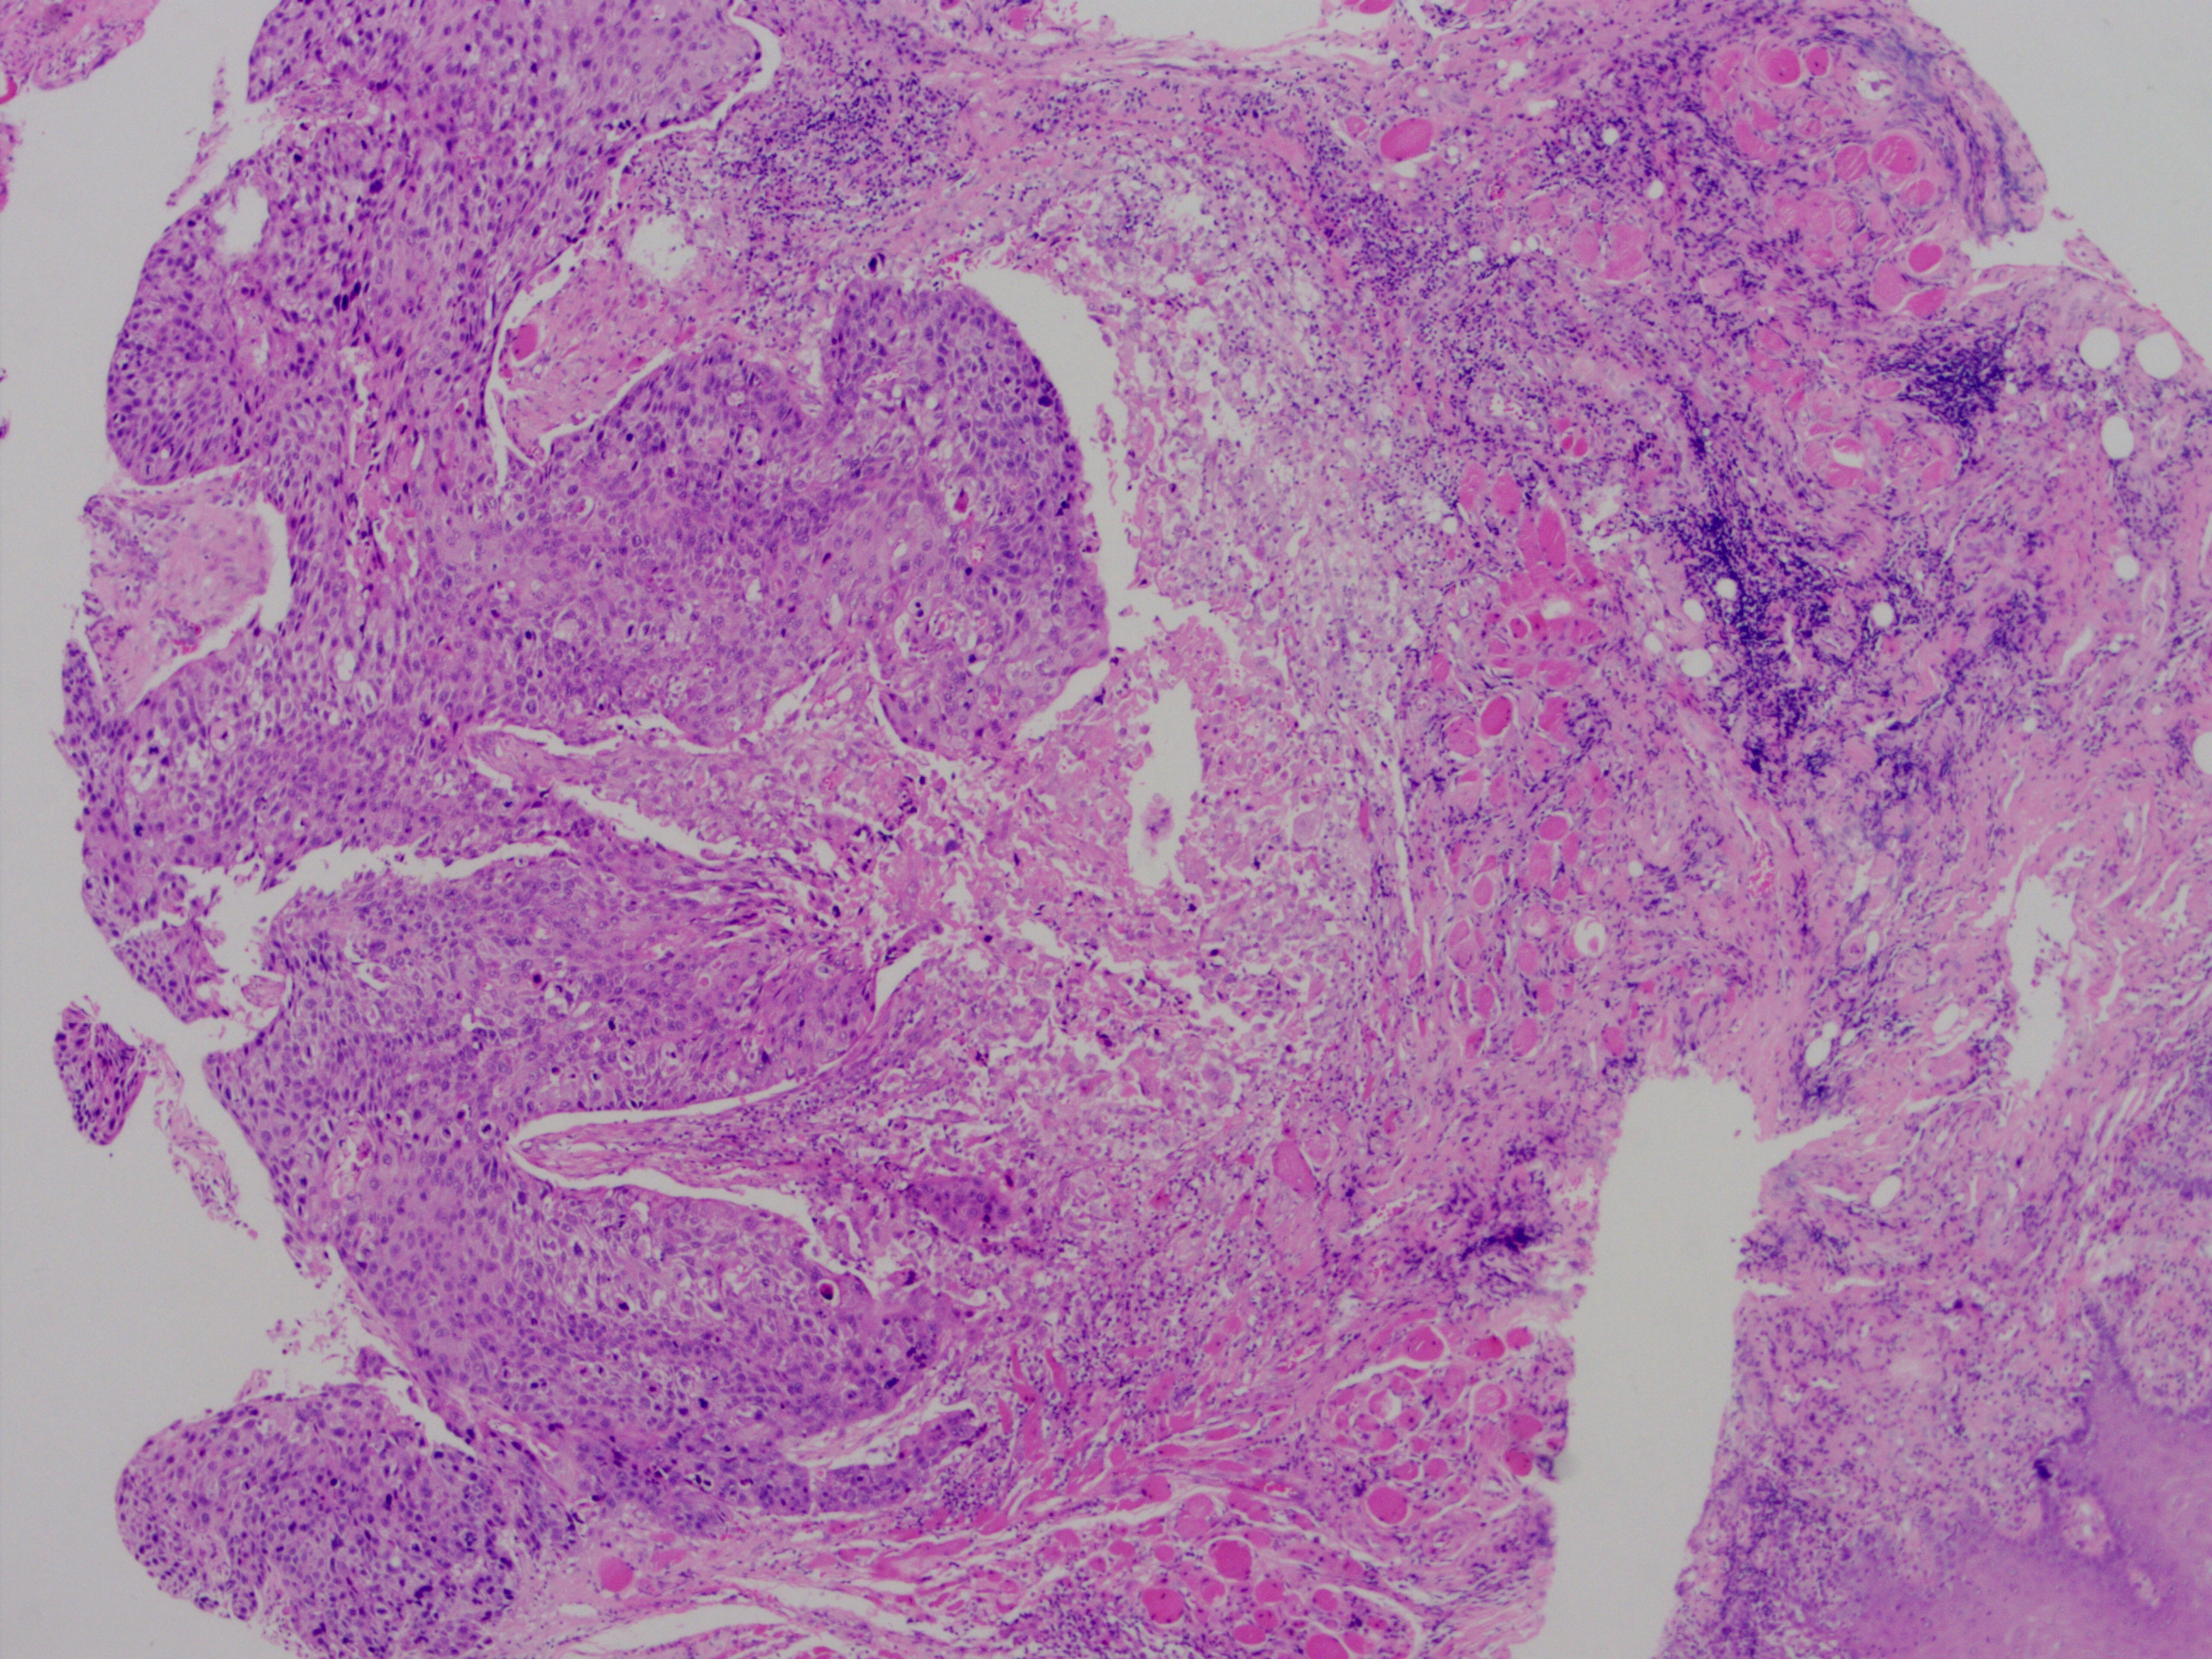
(H&E, ×40)
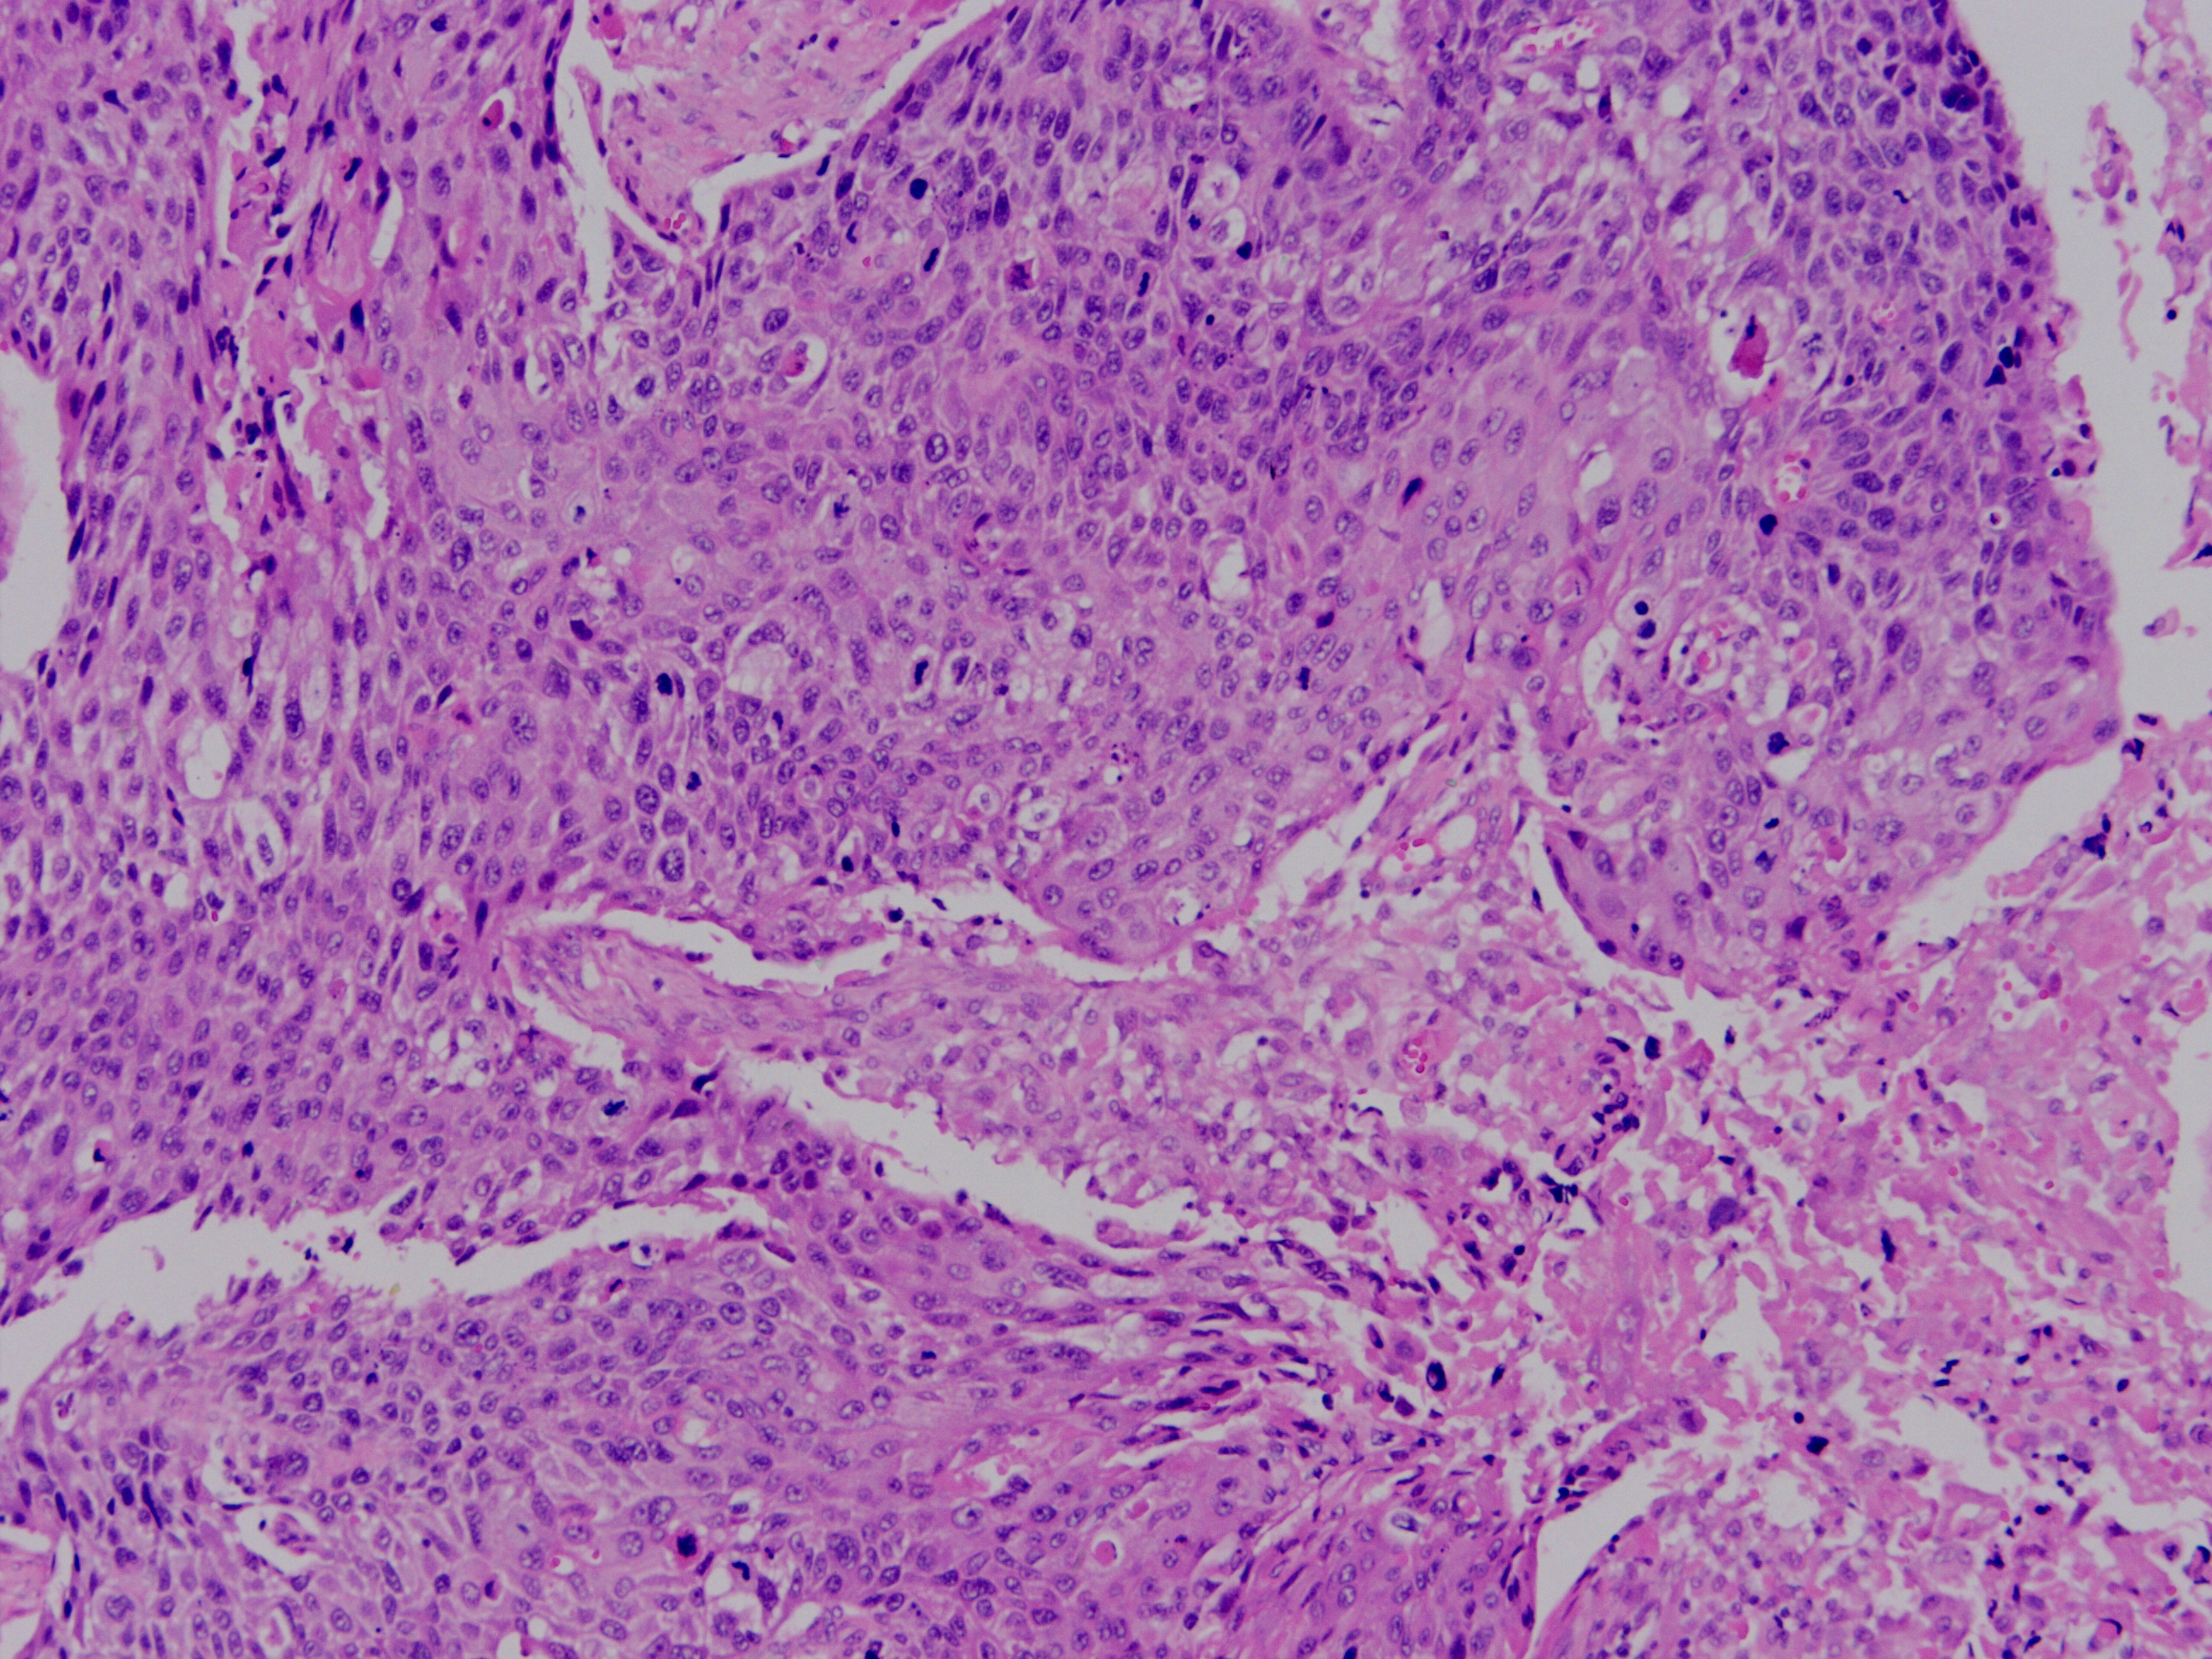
(H&E, ×100)
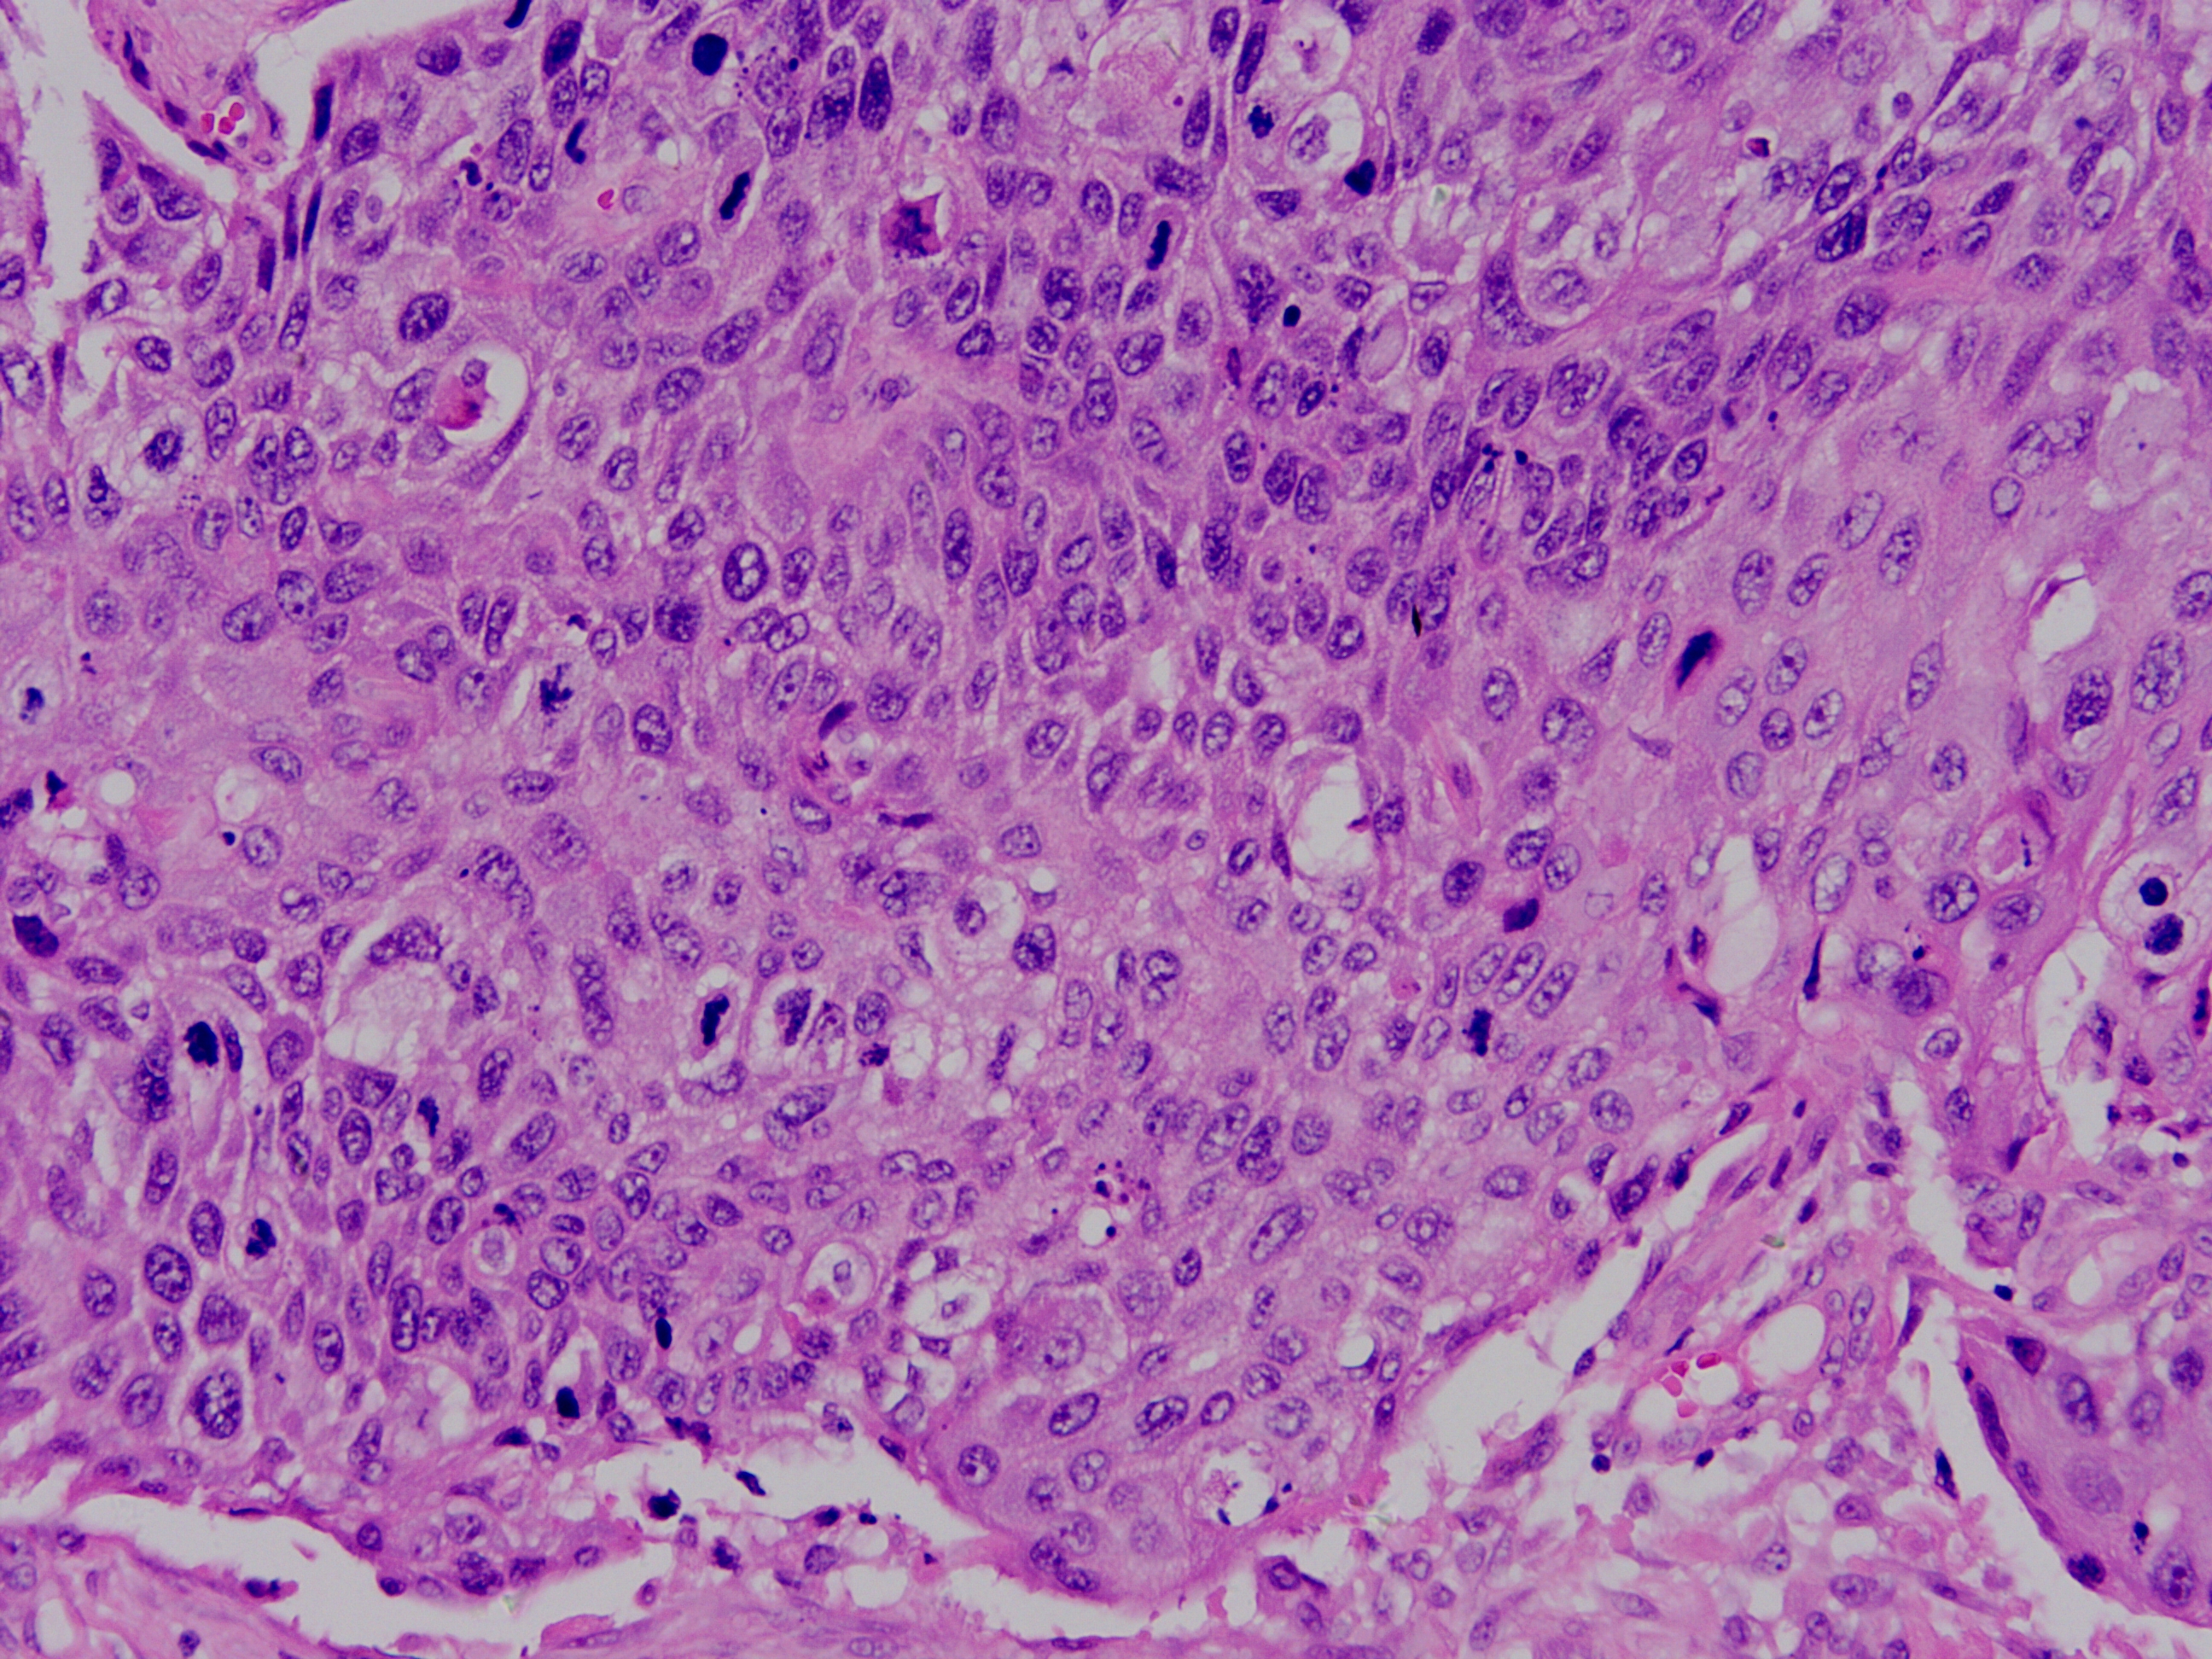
(H&E, ×200)
Histology of a lesion of the tongue (H&E). The pathologist photographed the tumor.
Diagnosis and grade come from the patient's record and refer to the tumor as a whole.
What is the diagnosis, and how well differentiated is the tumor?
Moderately differentiated squamous cell carcinoma (G2).